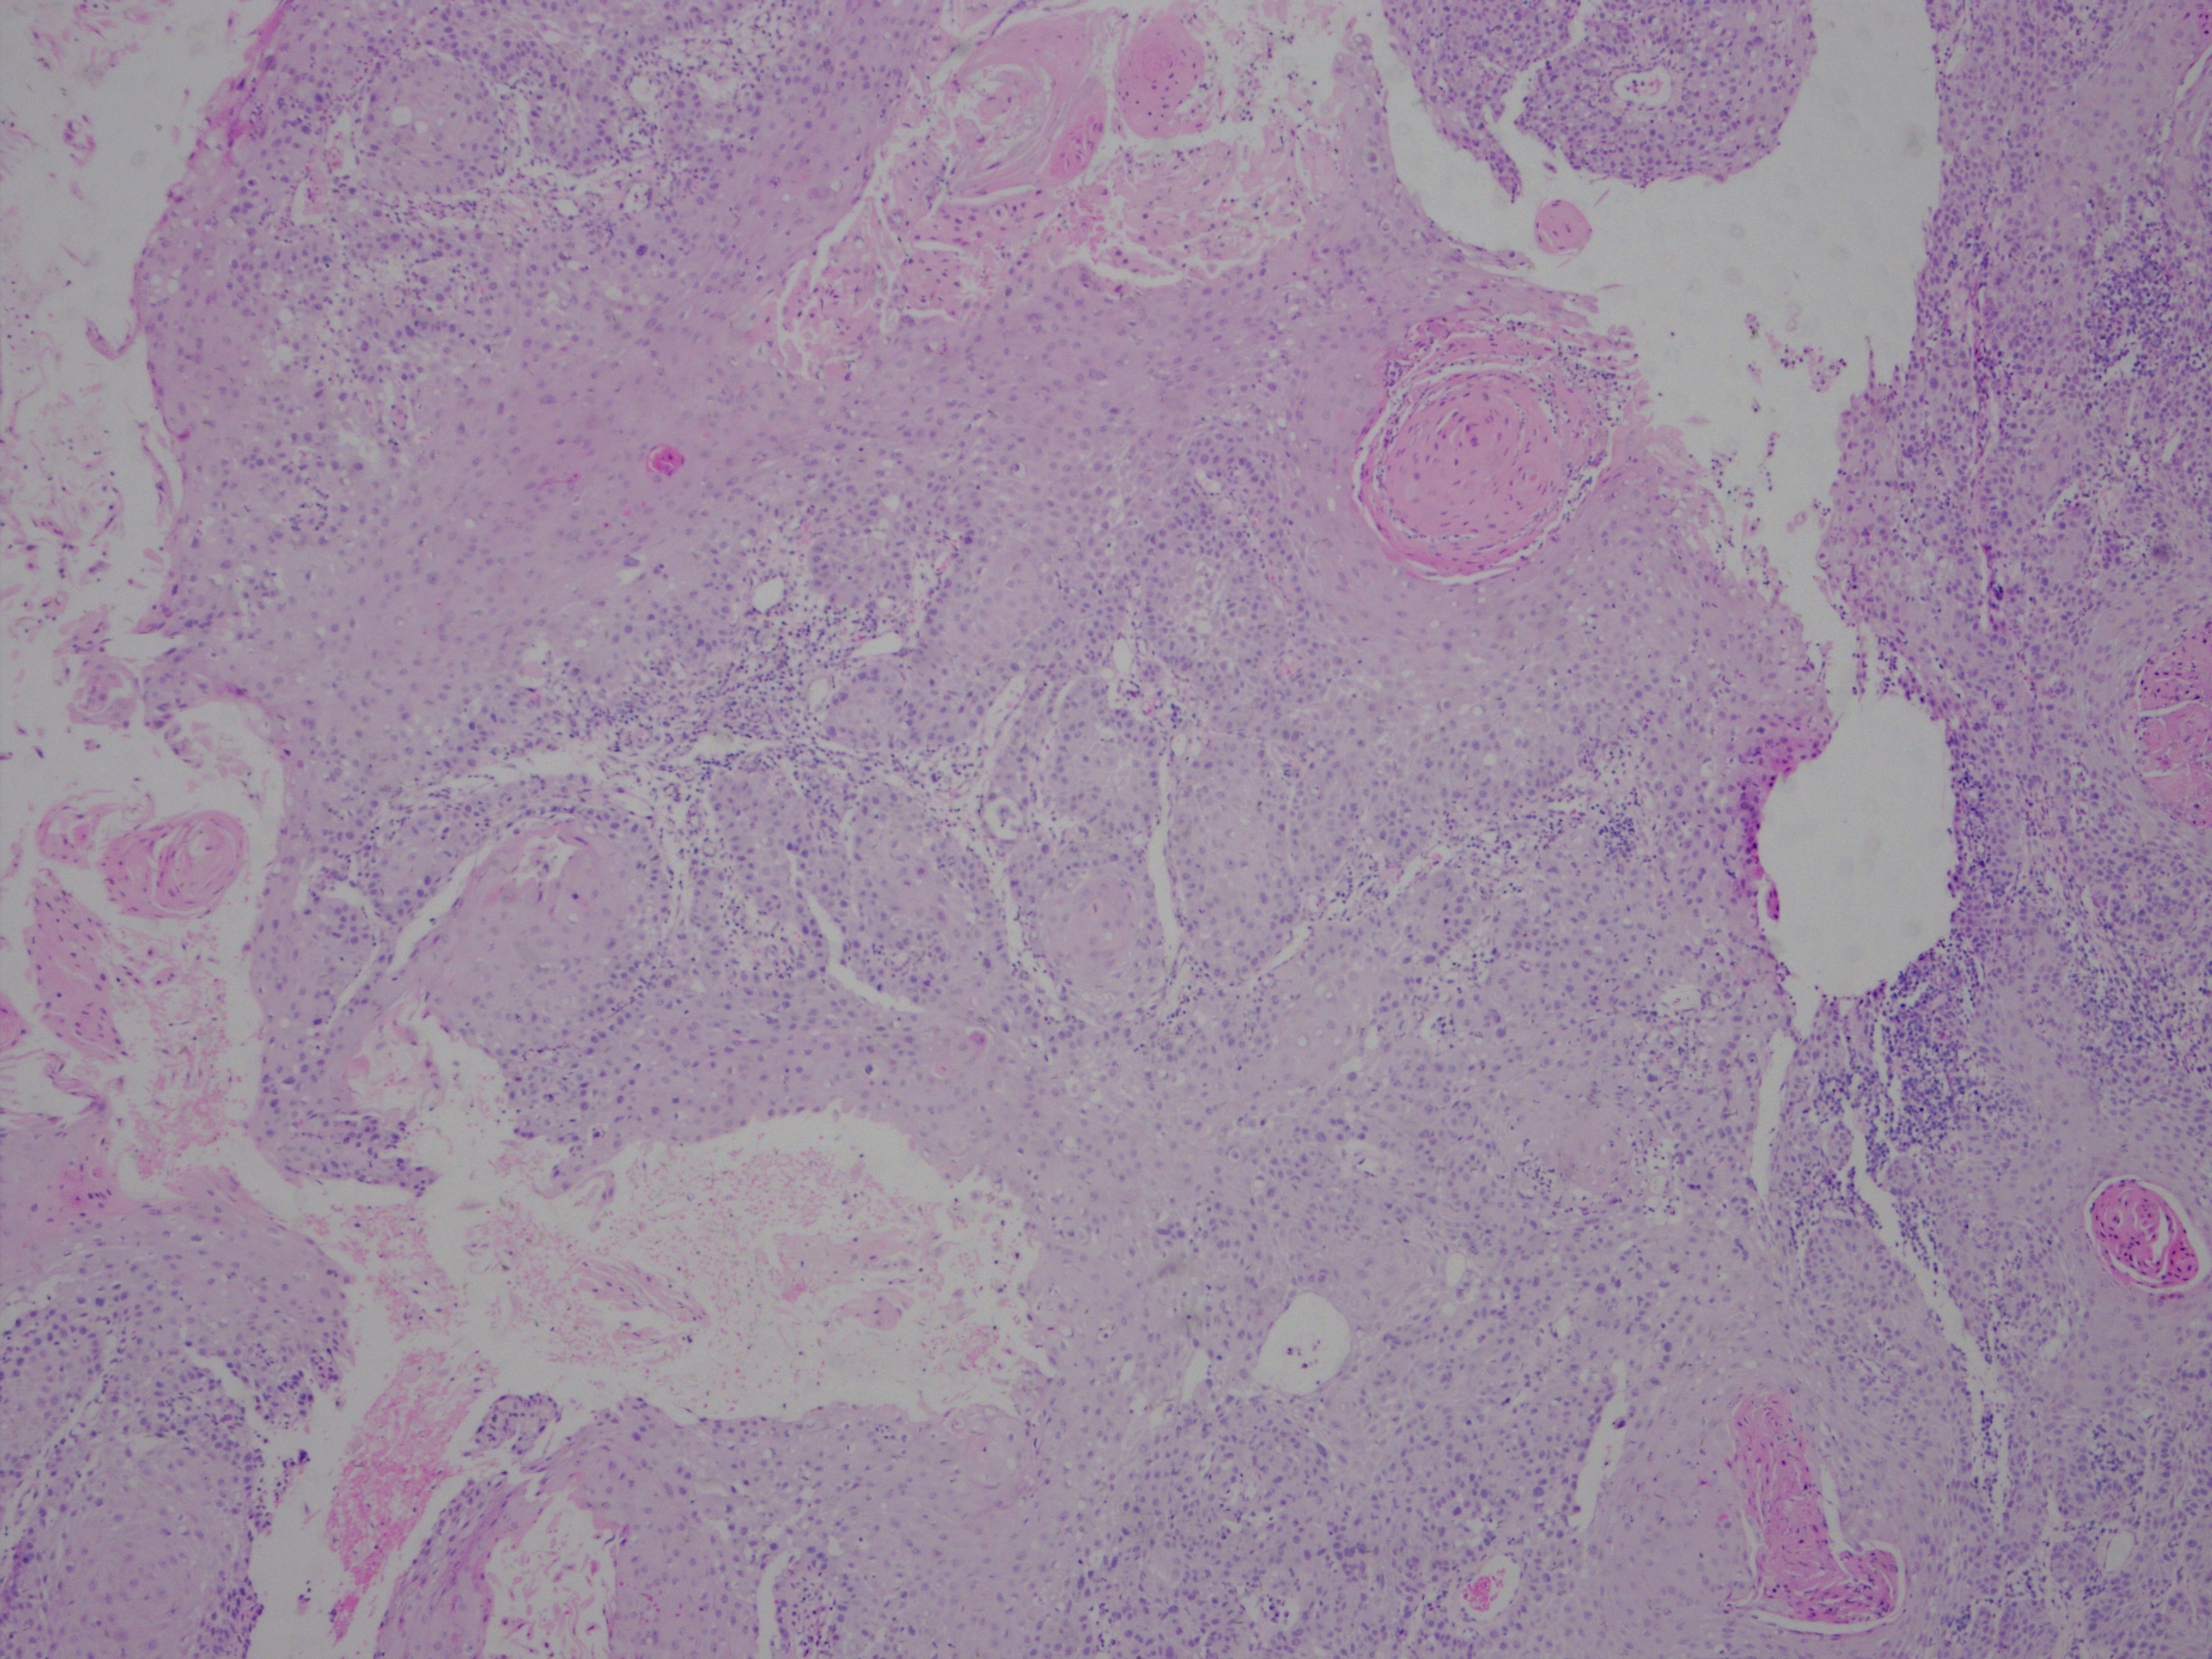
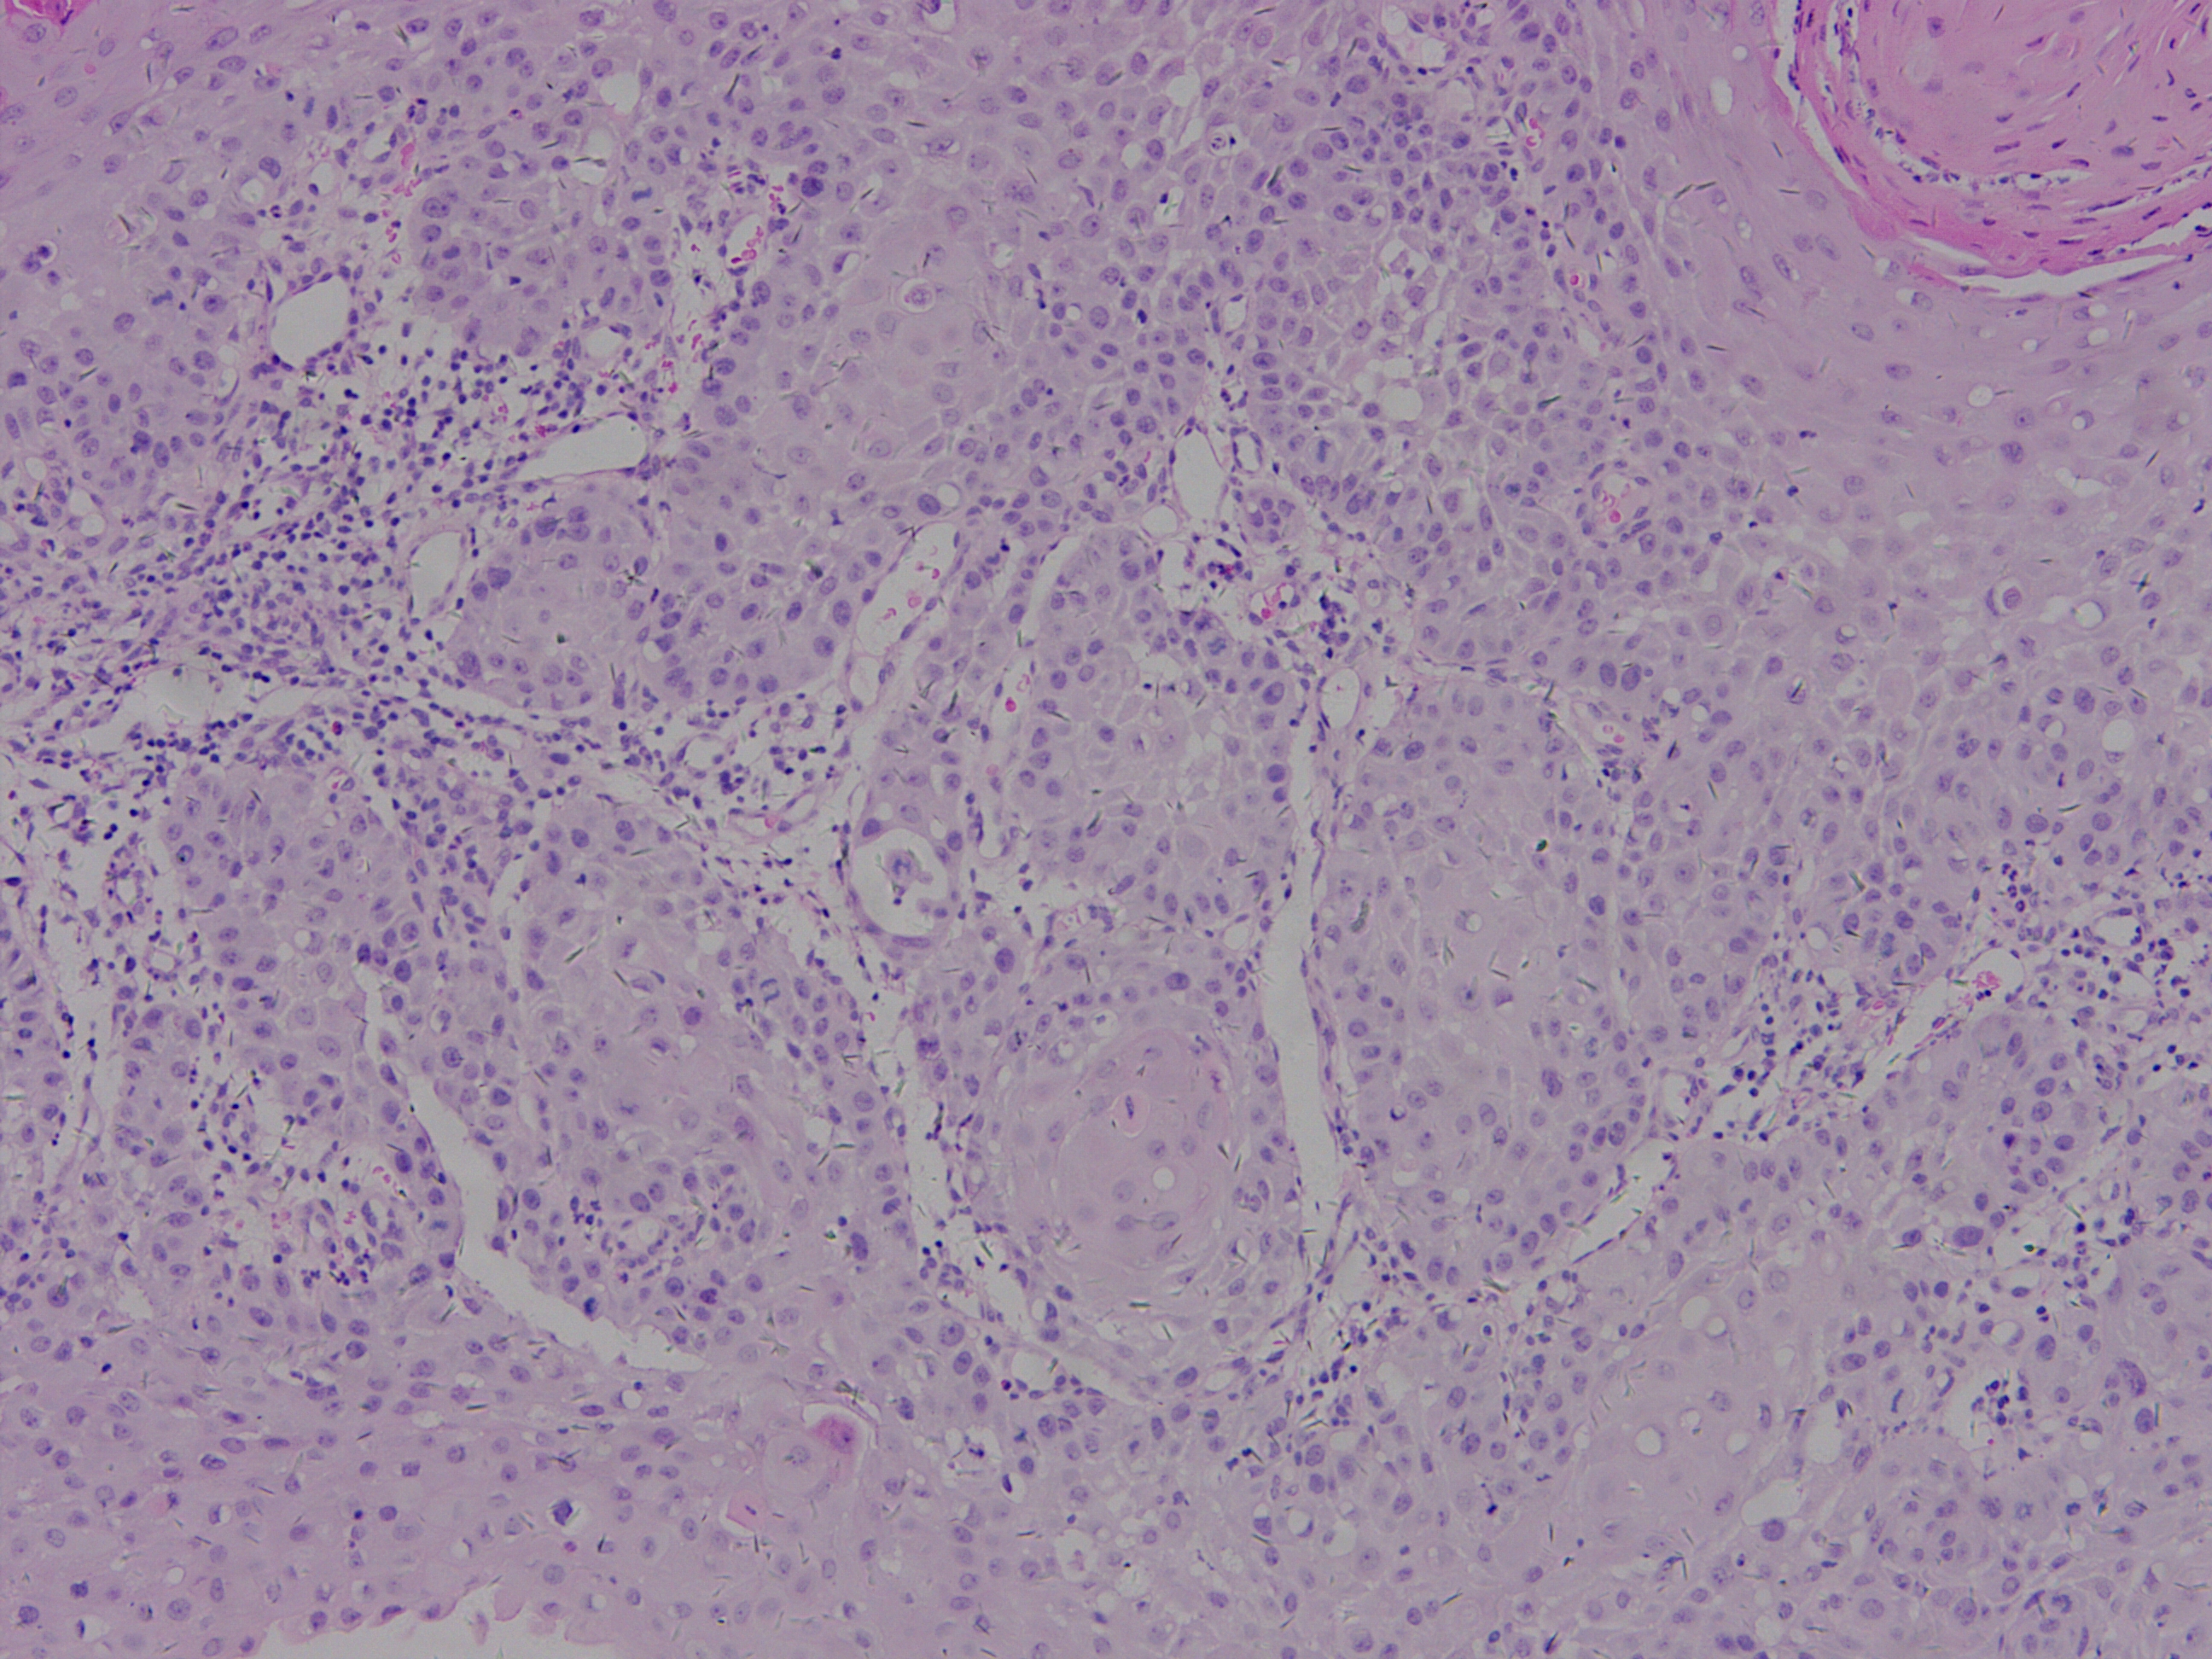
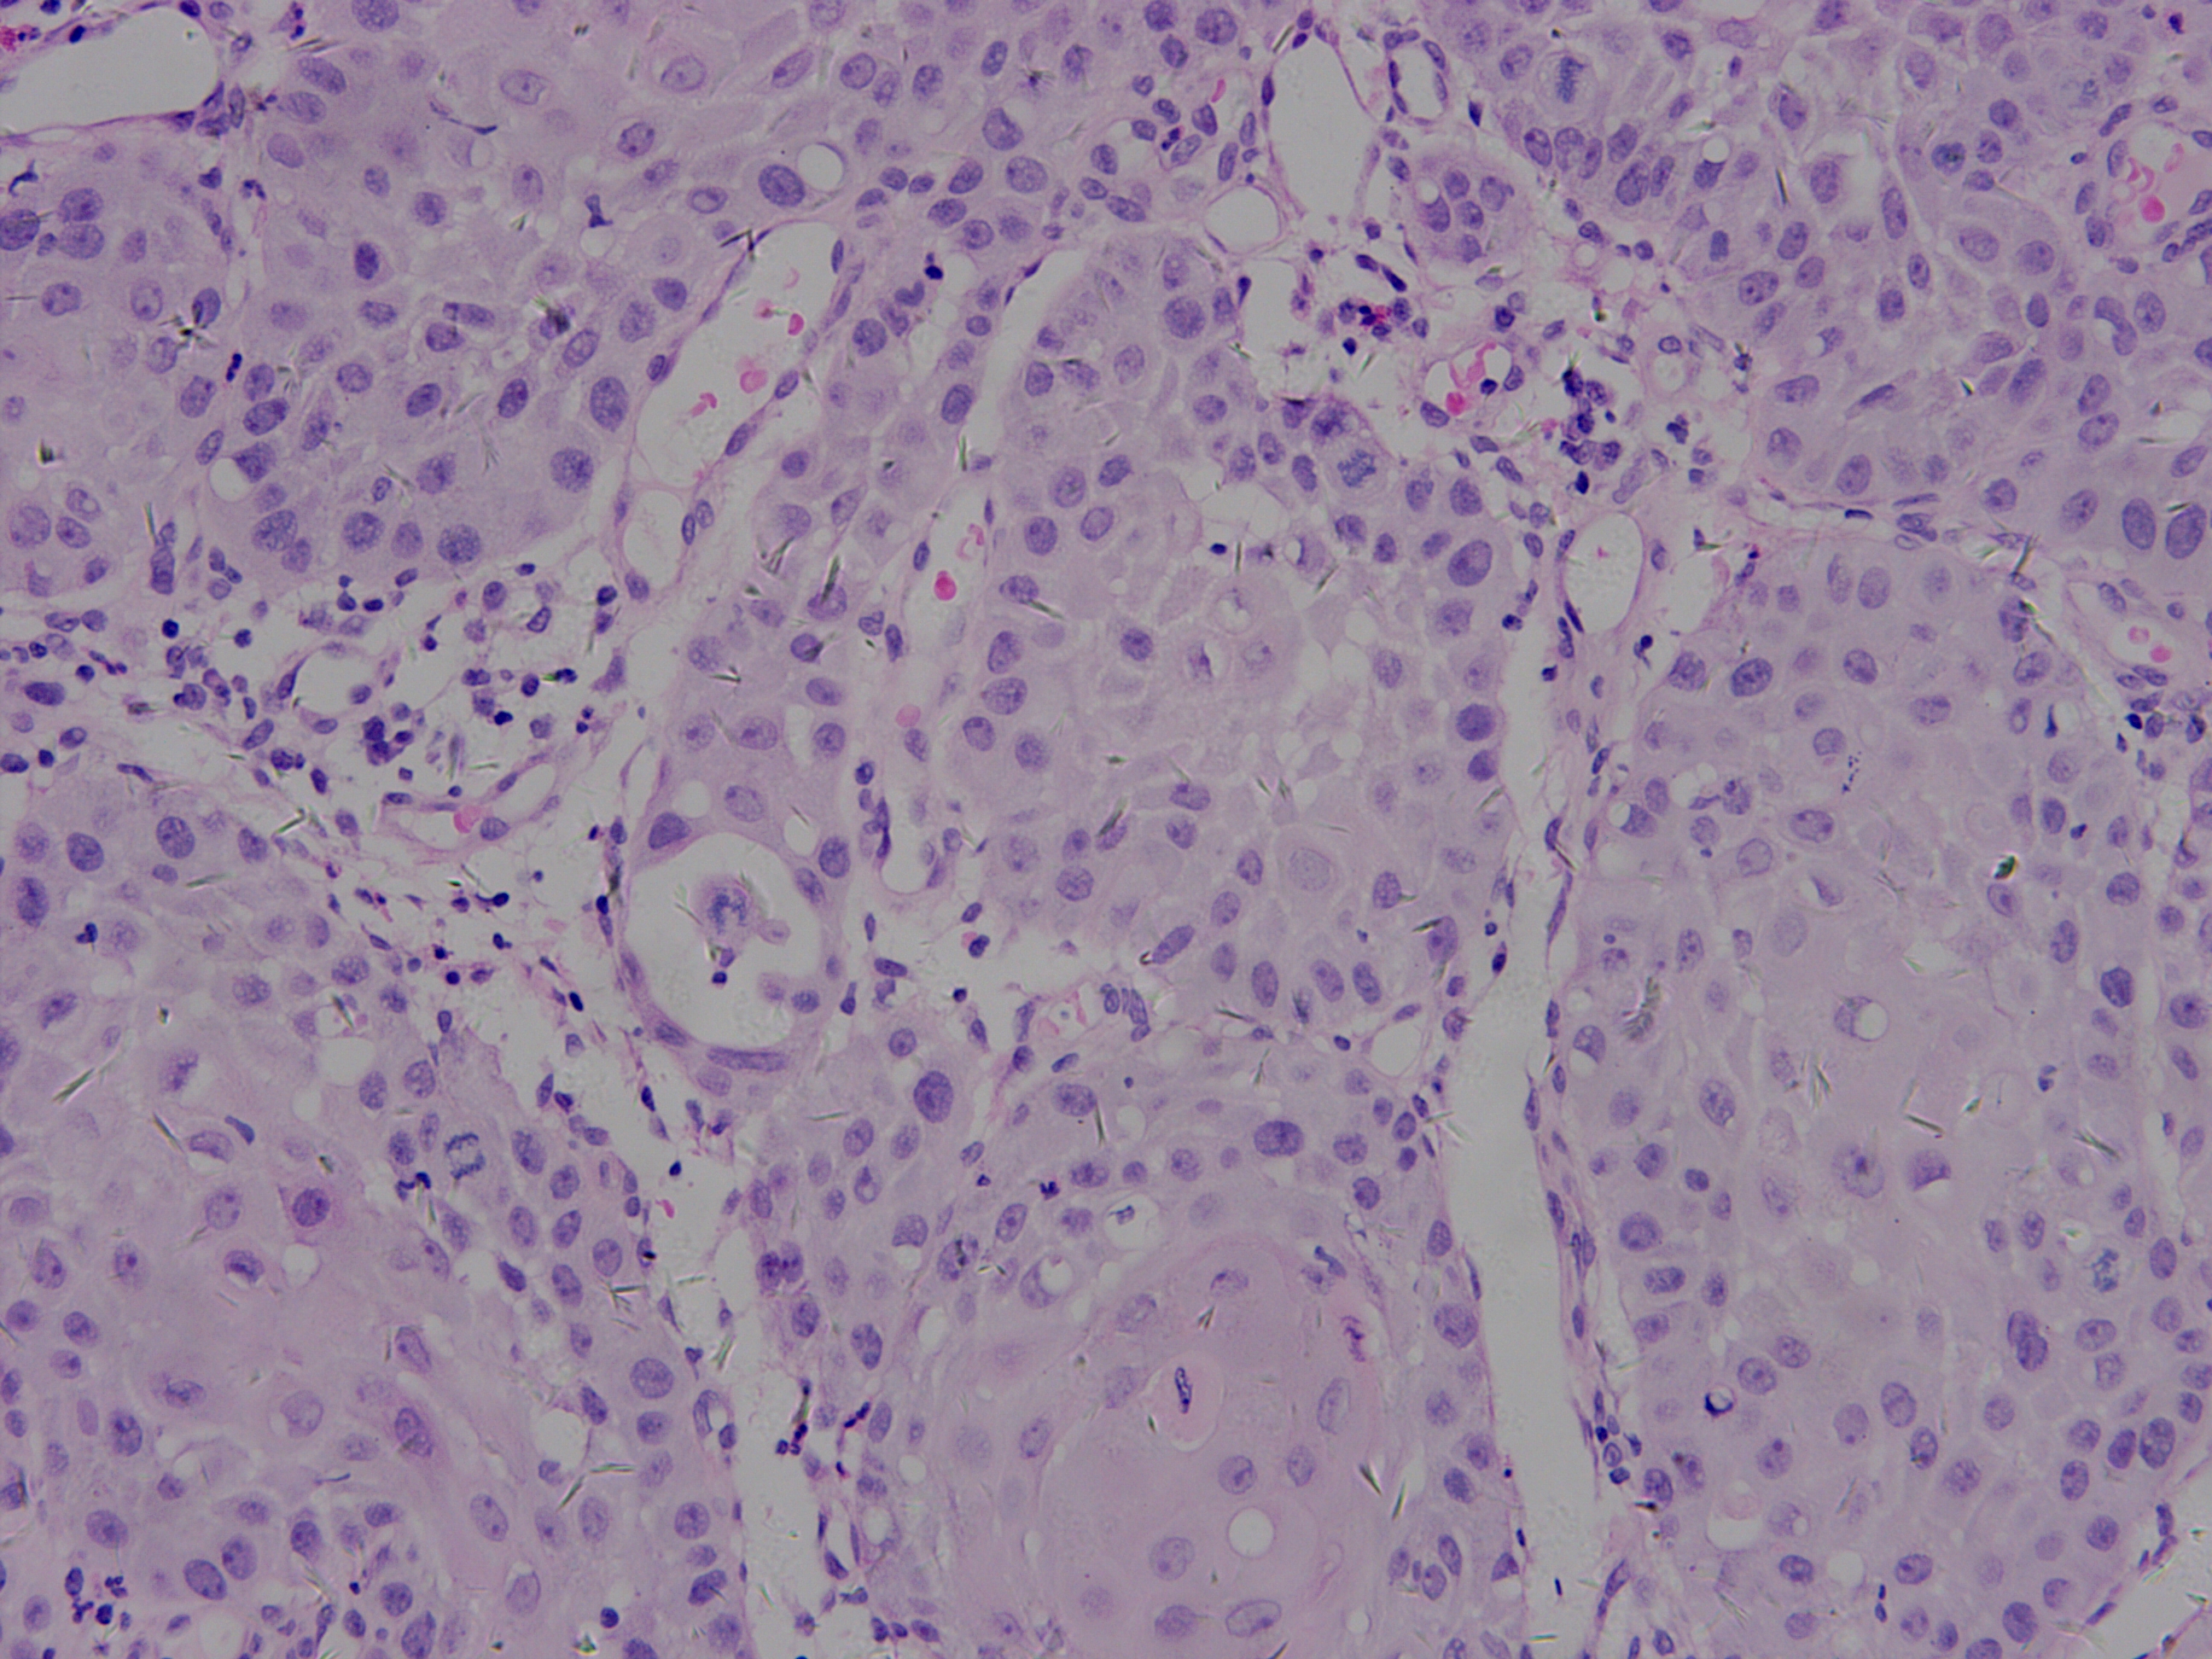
Light microscopy, hematoxylin and eosin stain, tissue from the gingiva or jaw. In view is the core of the tumor at total magnifications of 40×, 100× and 200×, in that order.
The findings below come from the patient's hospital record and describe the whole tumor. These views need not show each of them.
The diagnosis is well differentiated squamous cell carcinoma (G1). The record does not list perineural invasion (PNI) or intravascular tumor emboli. The surgical margin was recorded as clear of tumor.